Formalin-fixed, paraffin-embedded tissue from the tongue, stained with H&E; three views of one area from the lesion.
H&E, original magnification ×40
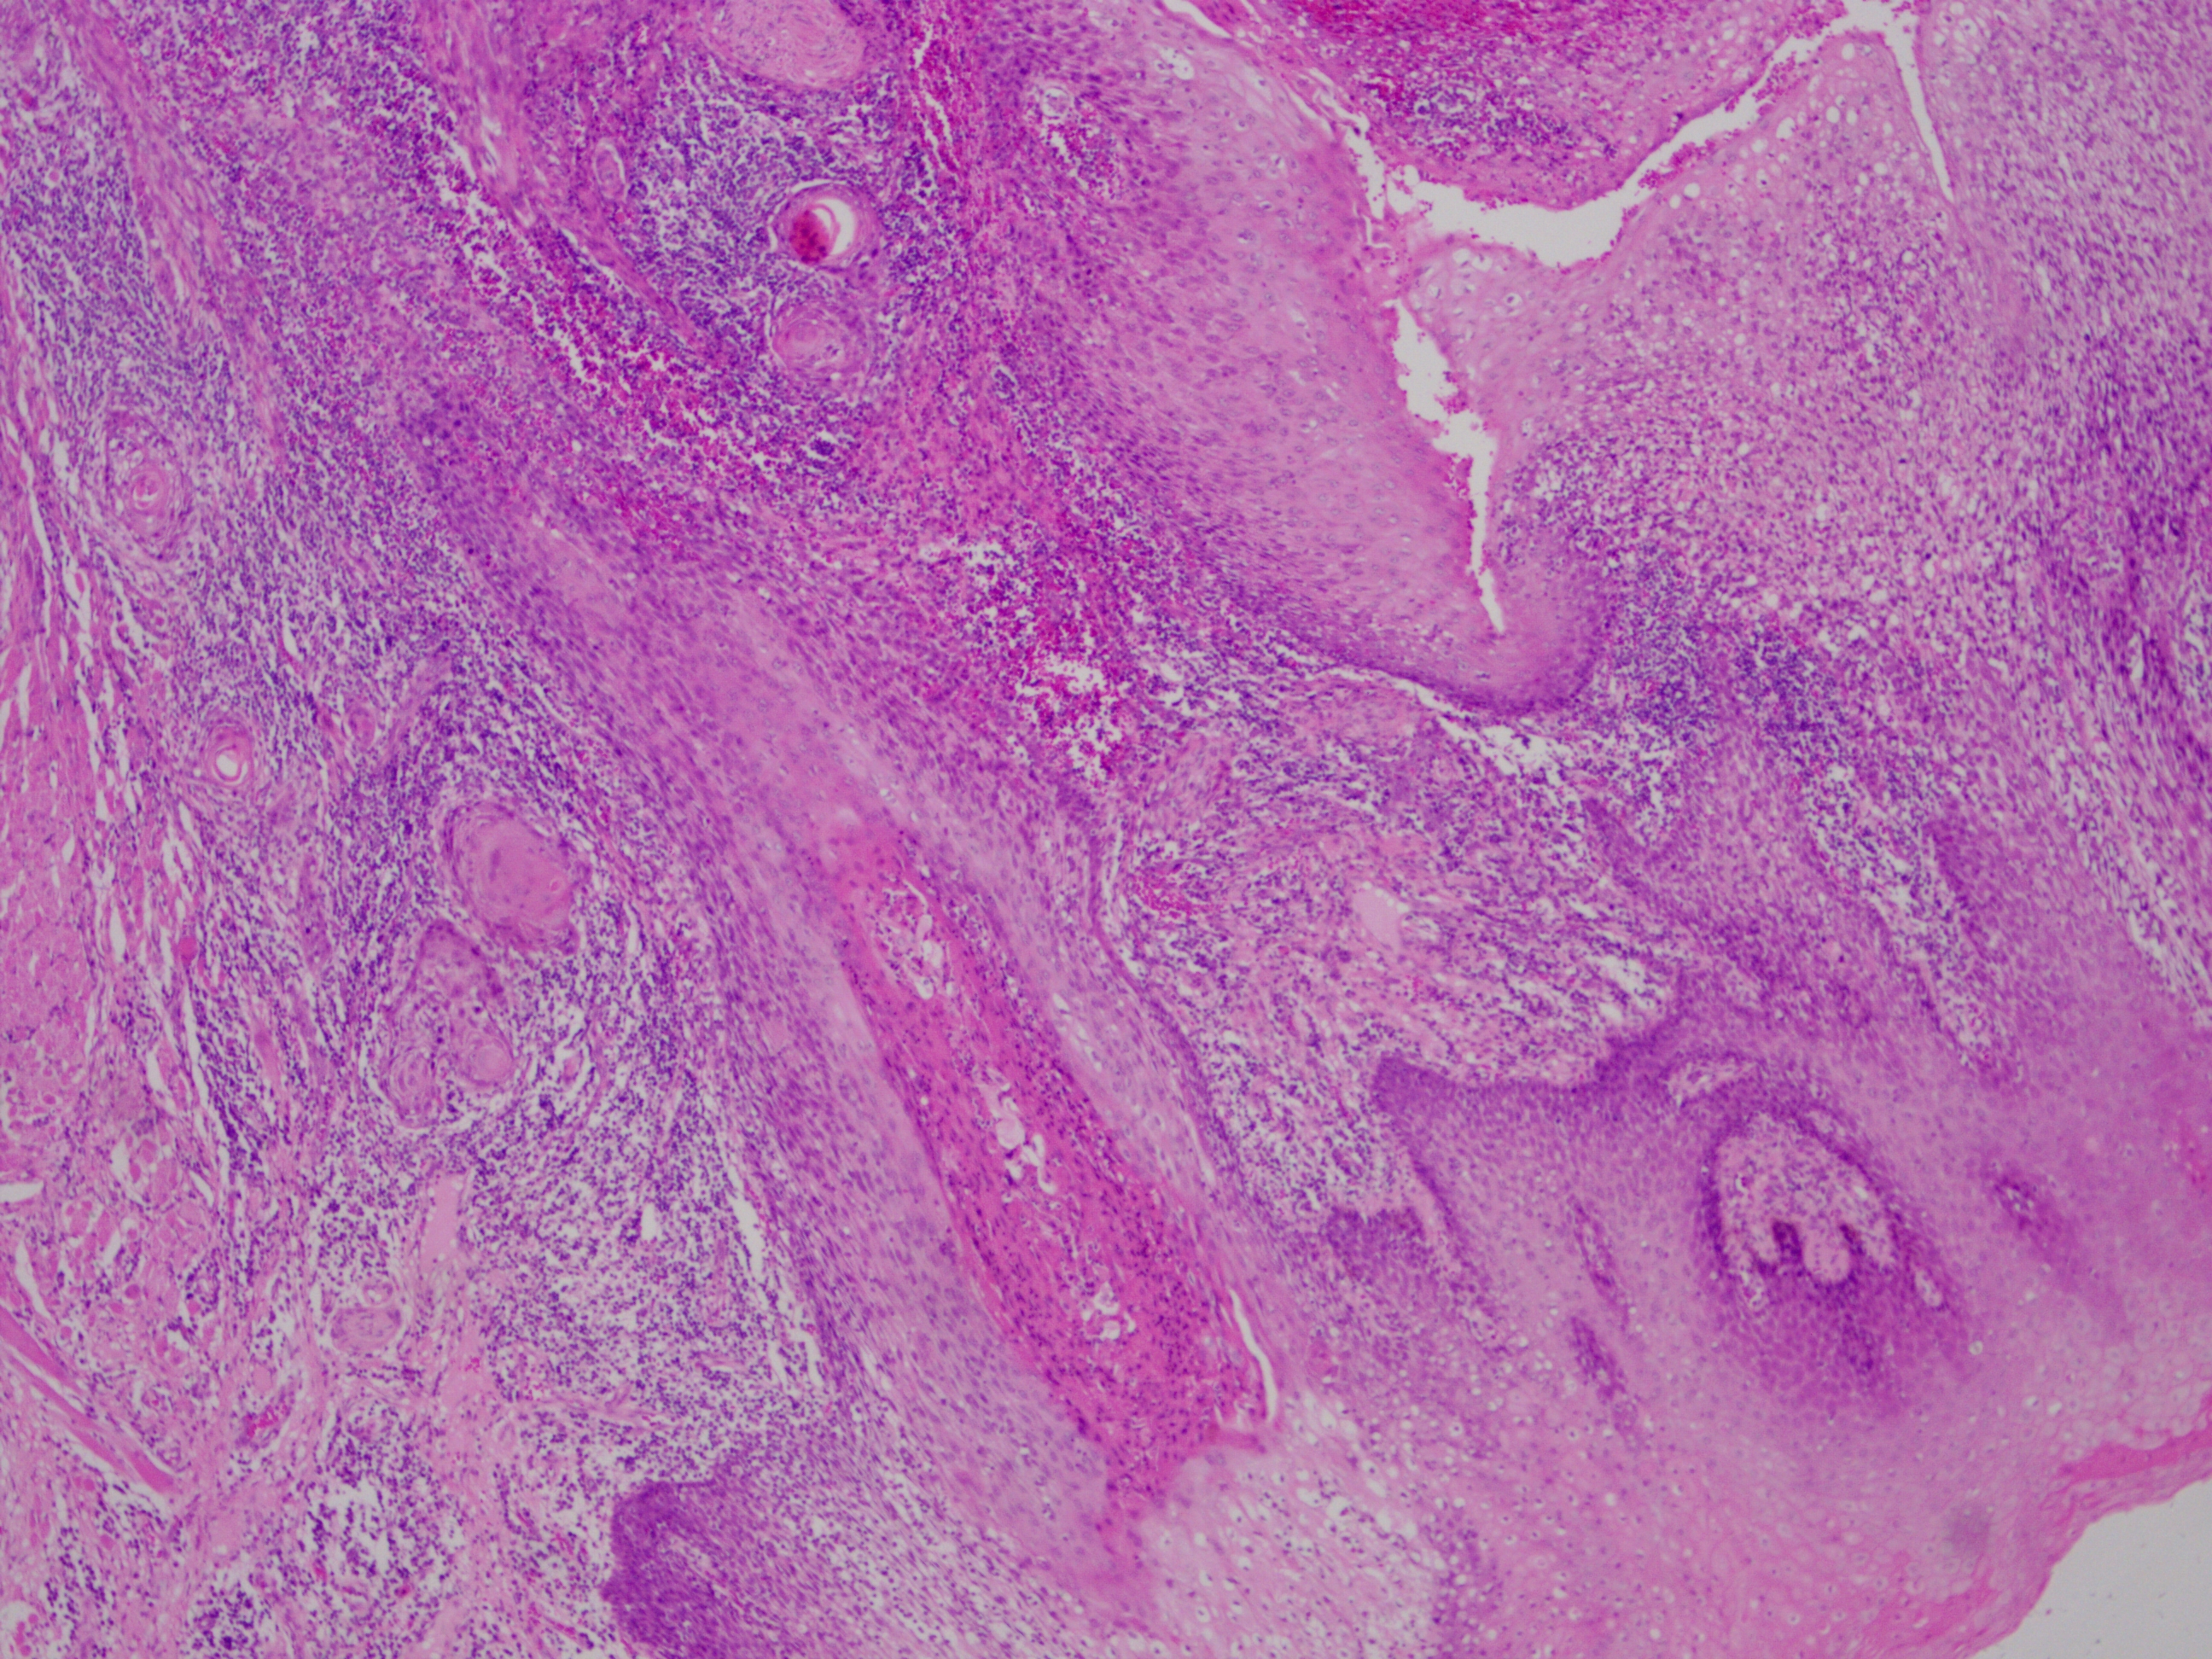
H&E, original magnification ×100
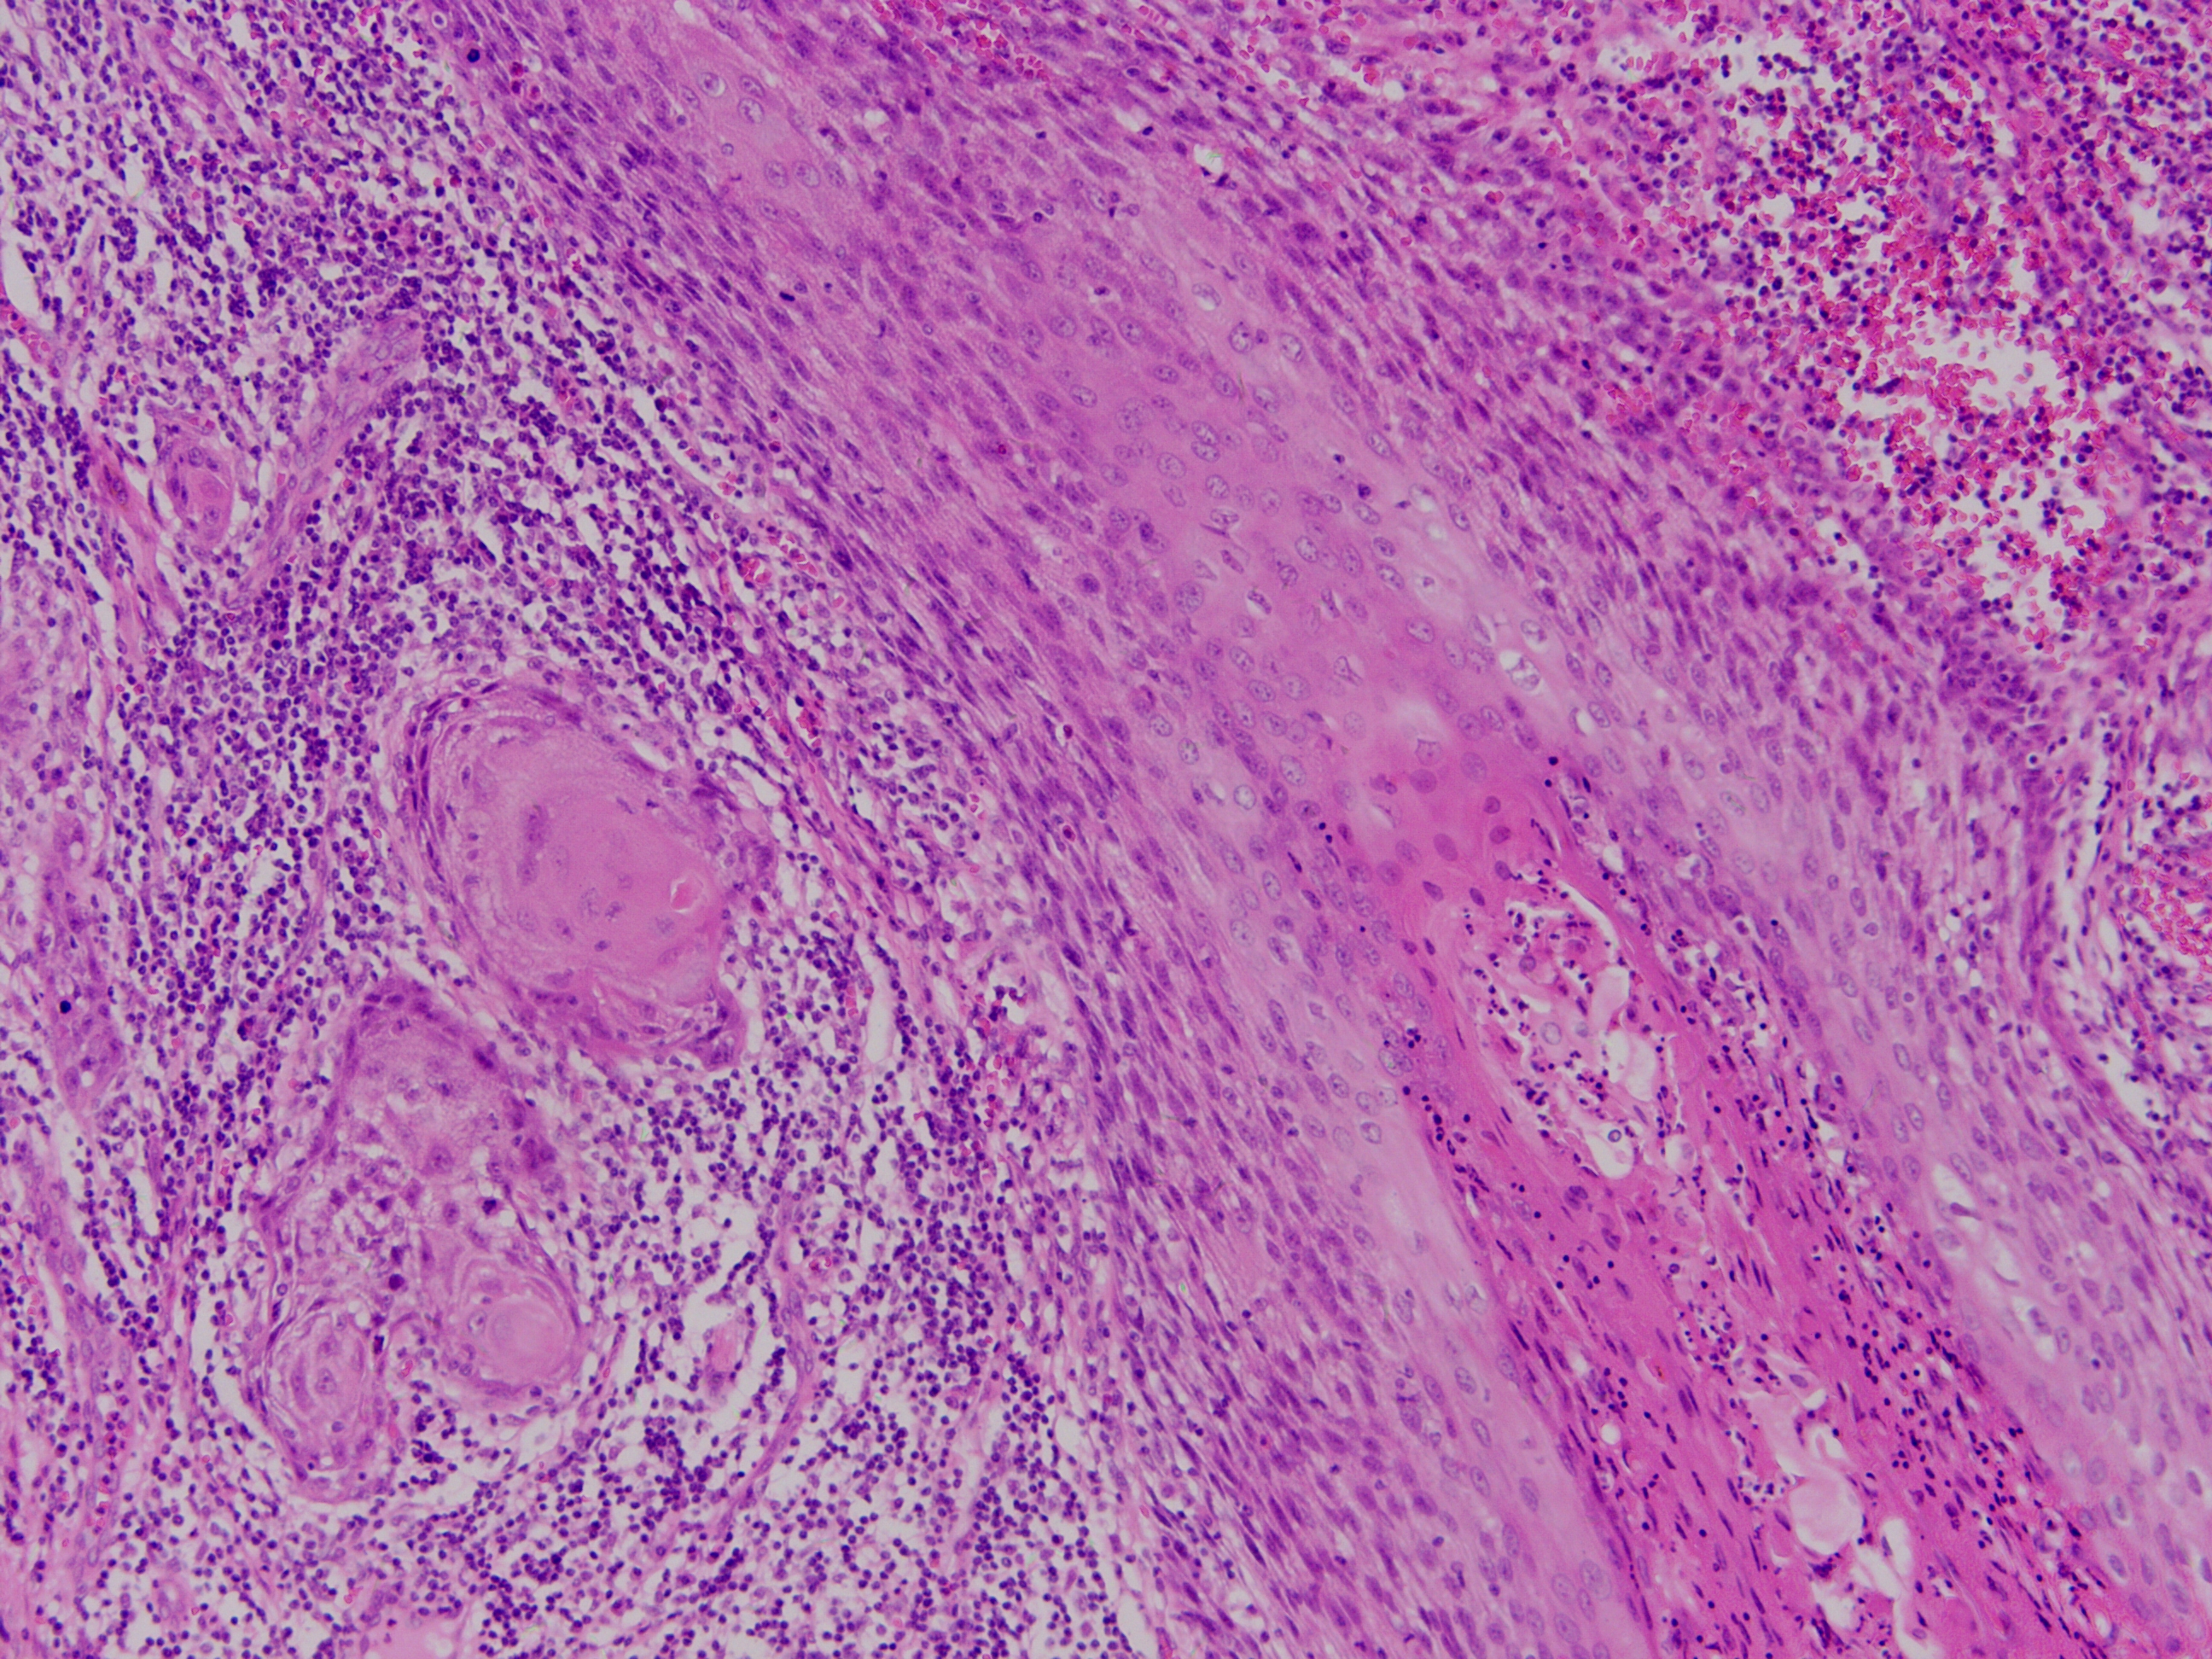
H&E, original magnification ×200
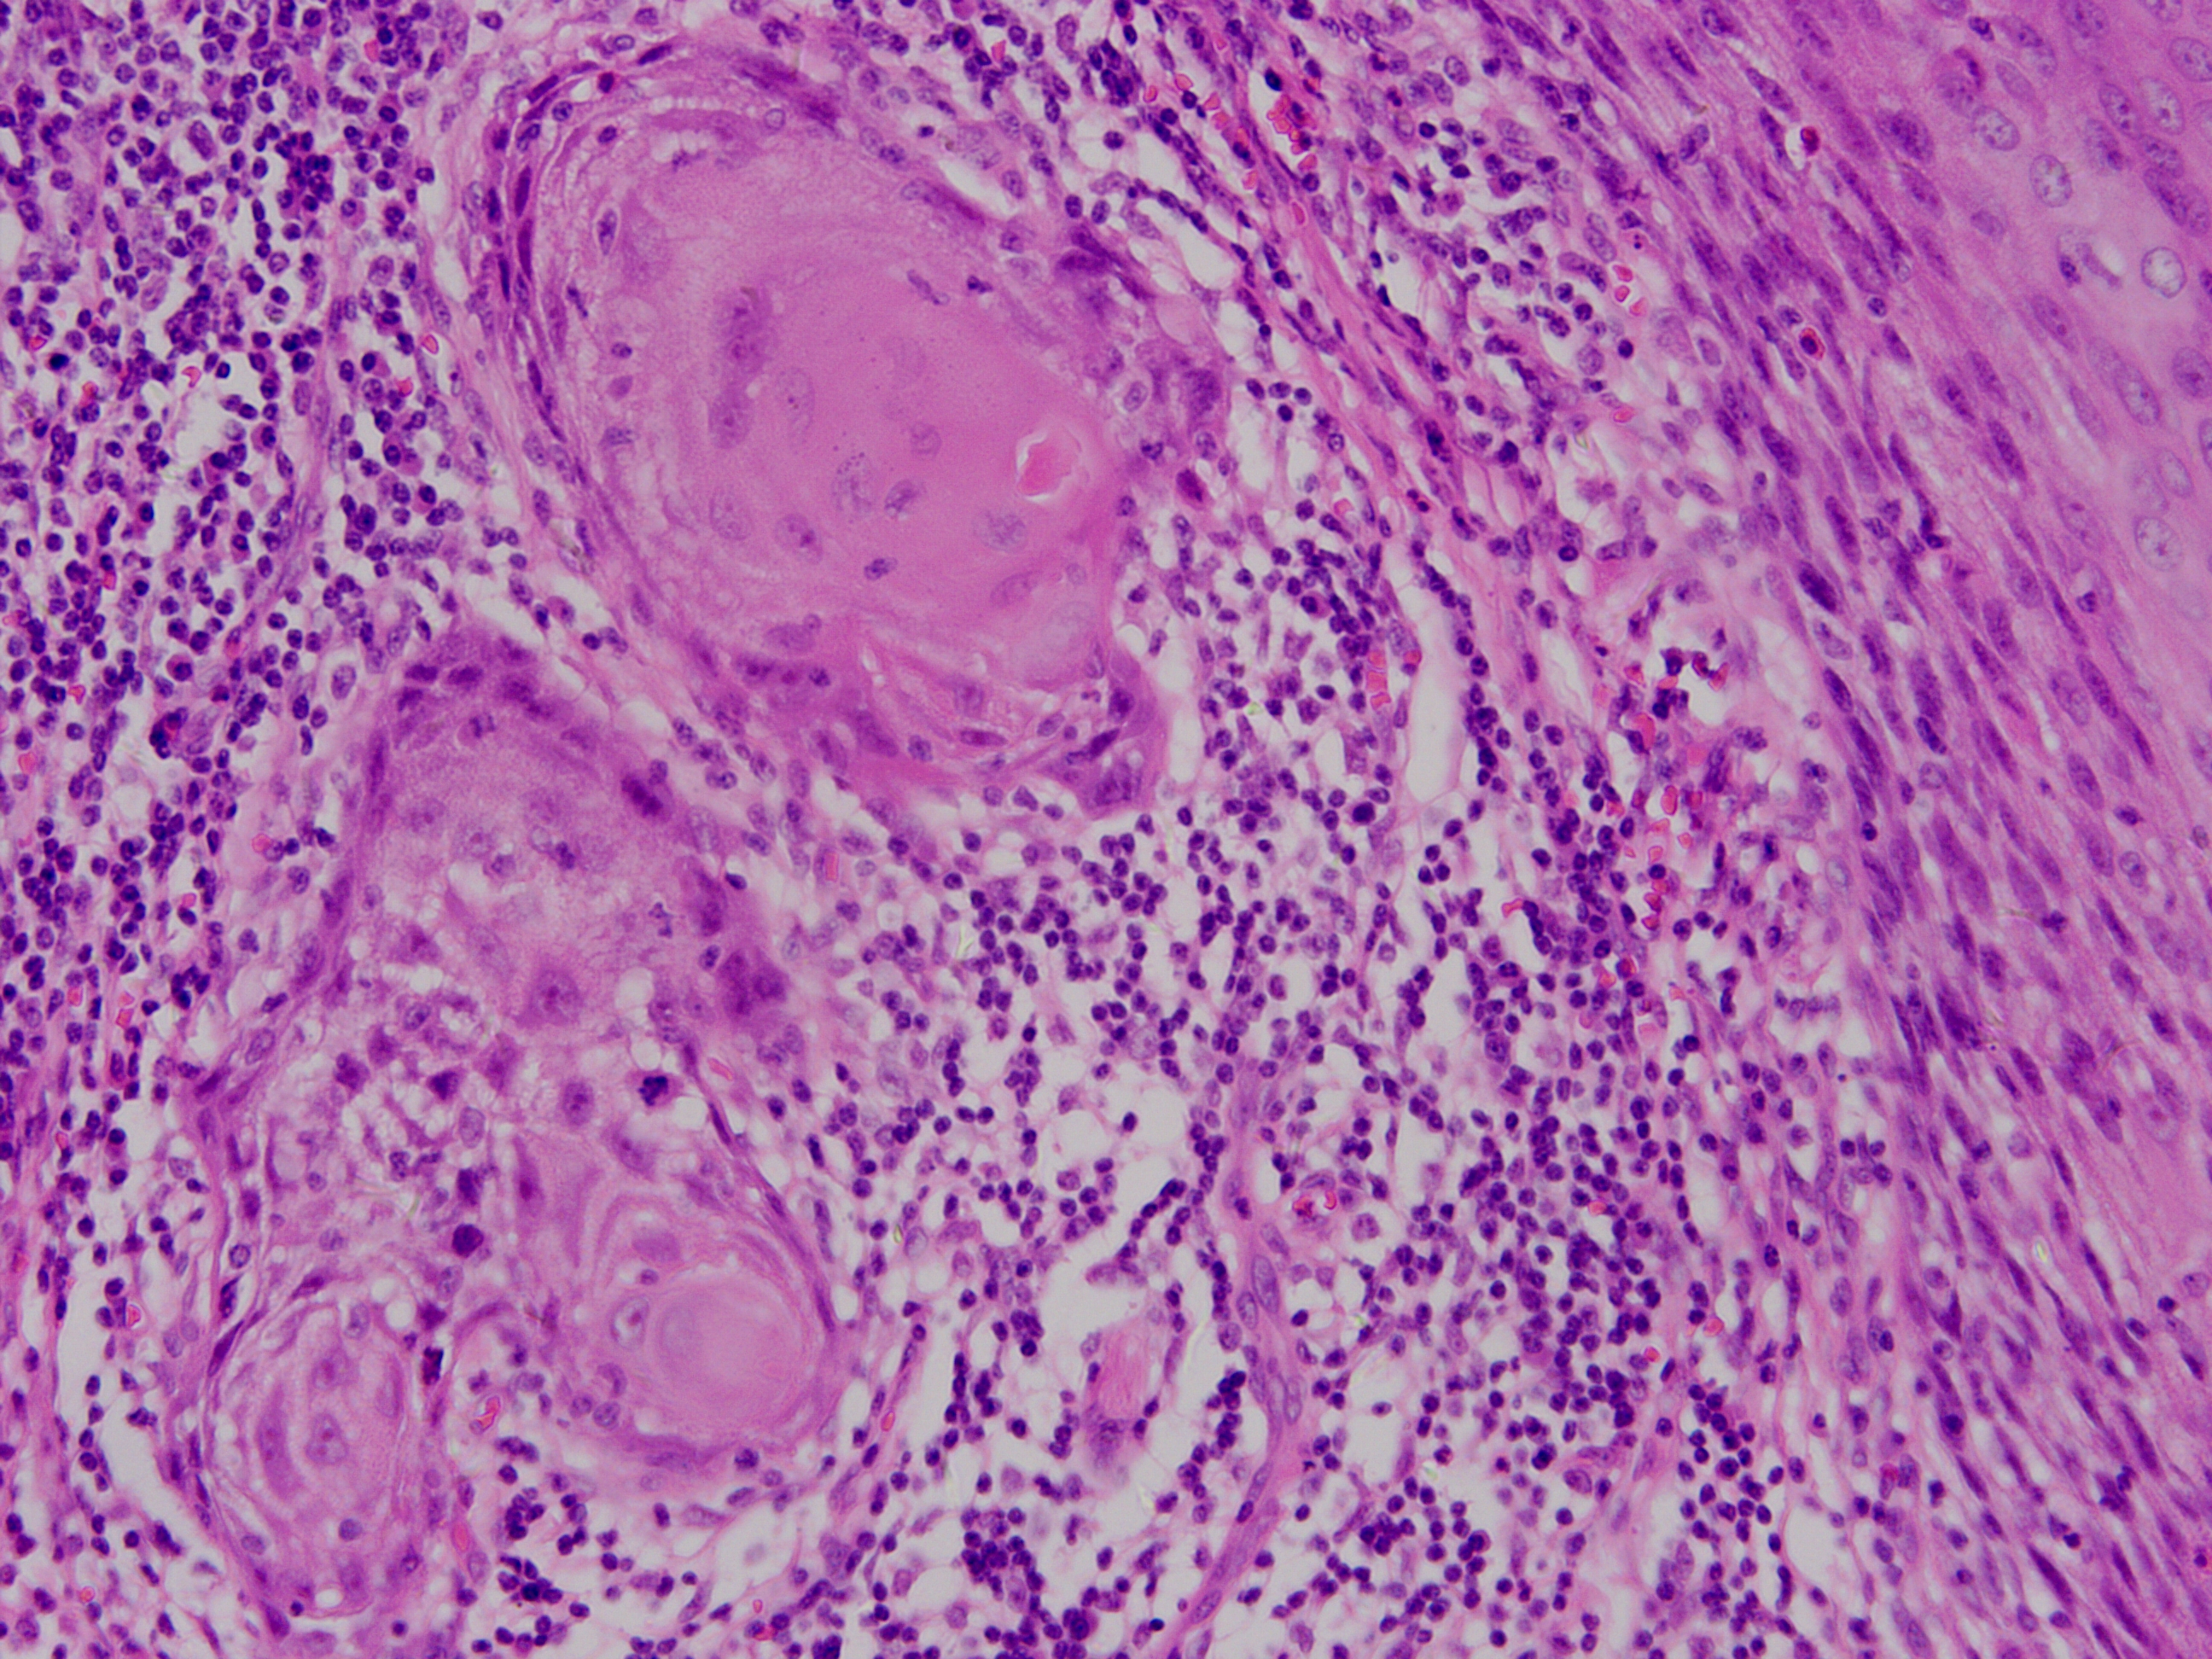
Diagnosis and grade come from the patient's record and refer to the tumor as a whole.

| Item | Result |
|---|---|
| Diagnosis | oral squamous cell carcinoma |
| Tumor differentiation | moderately differentiated |